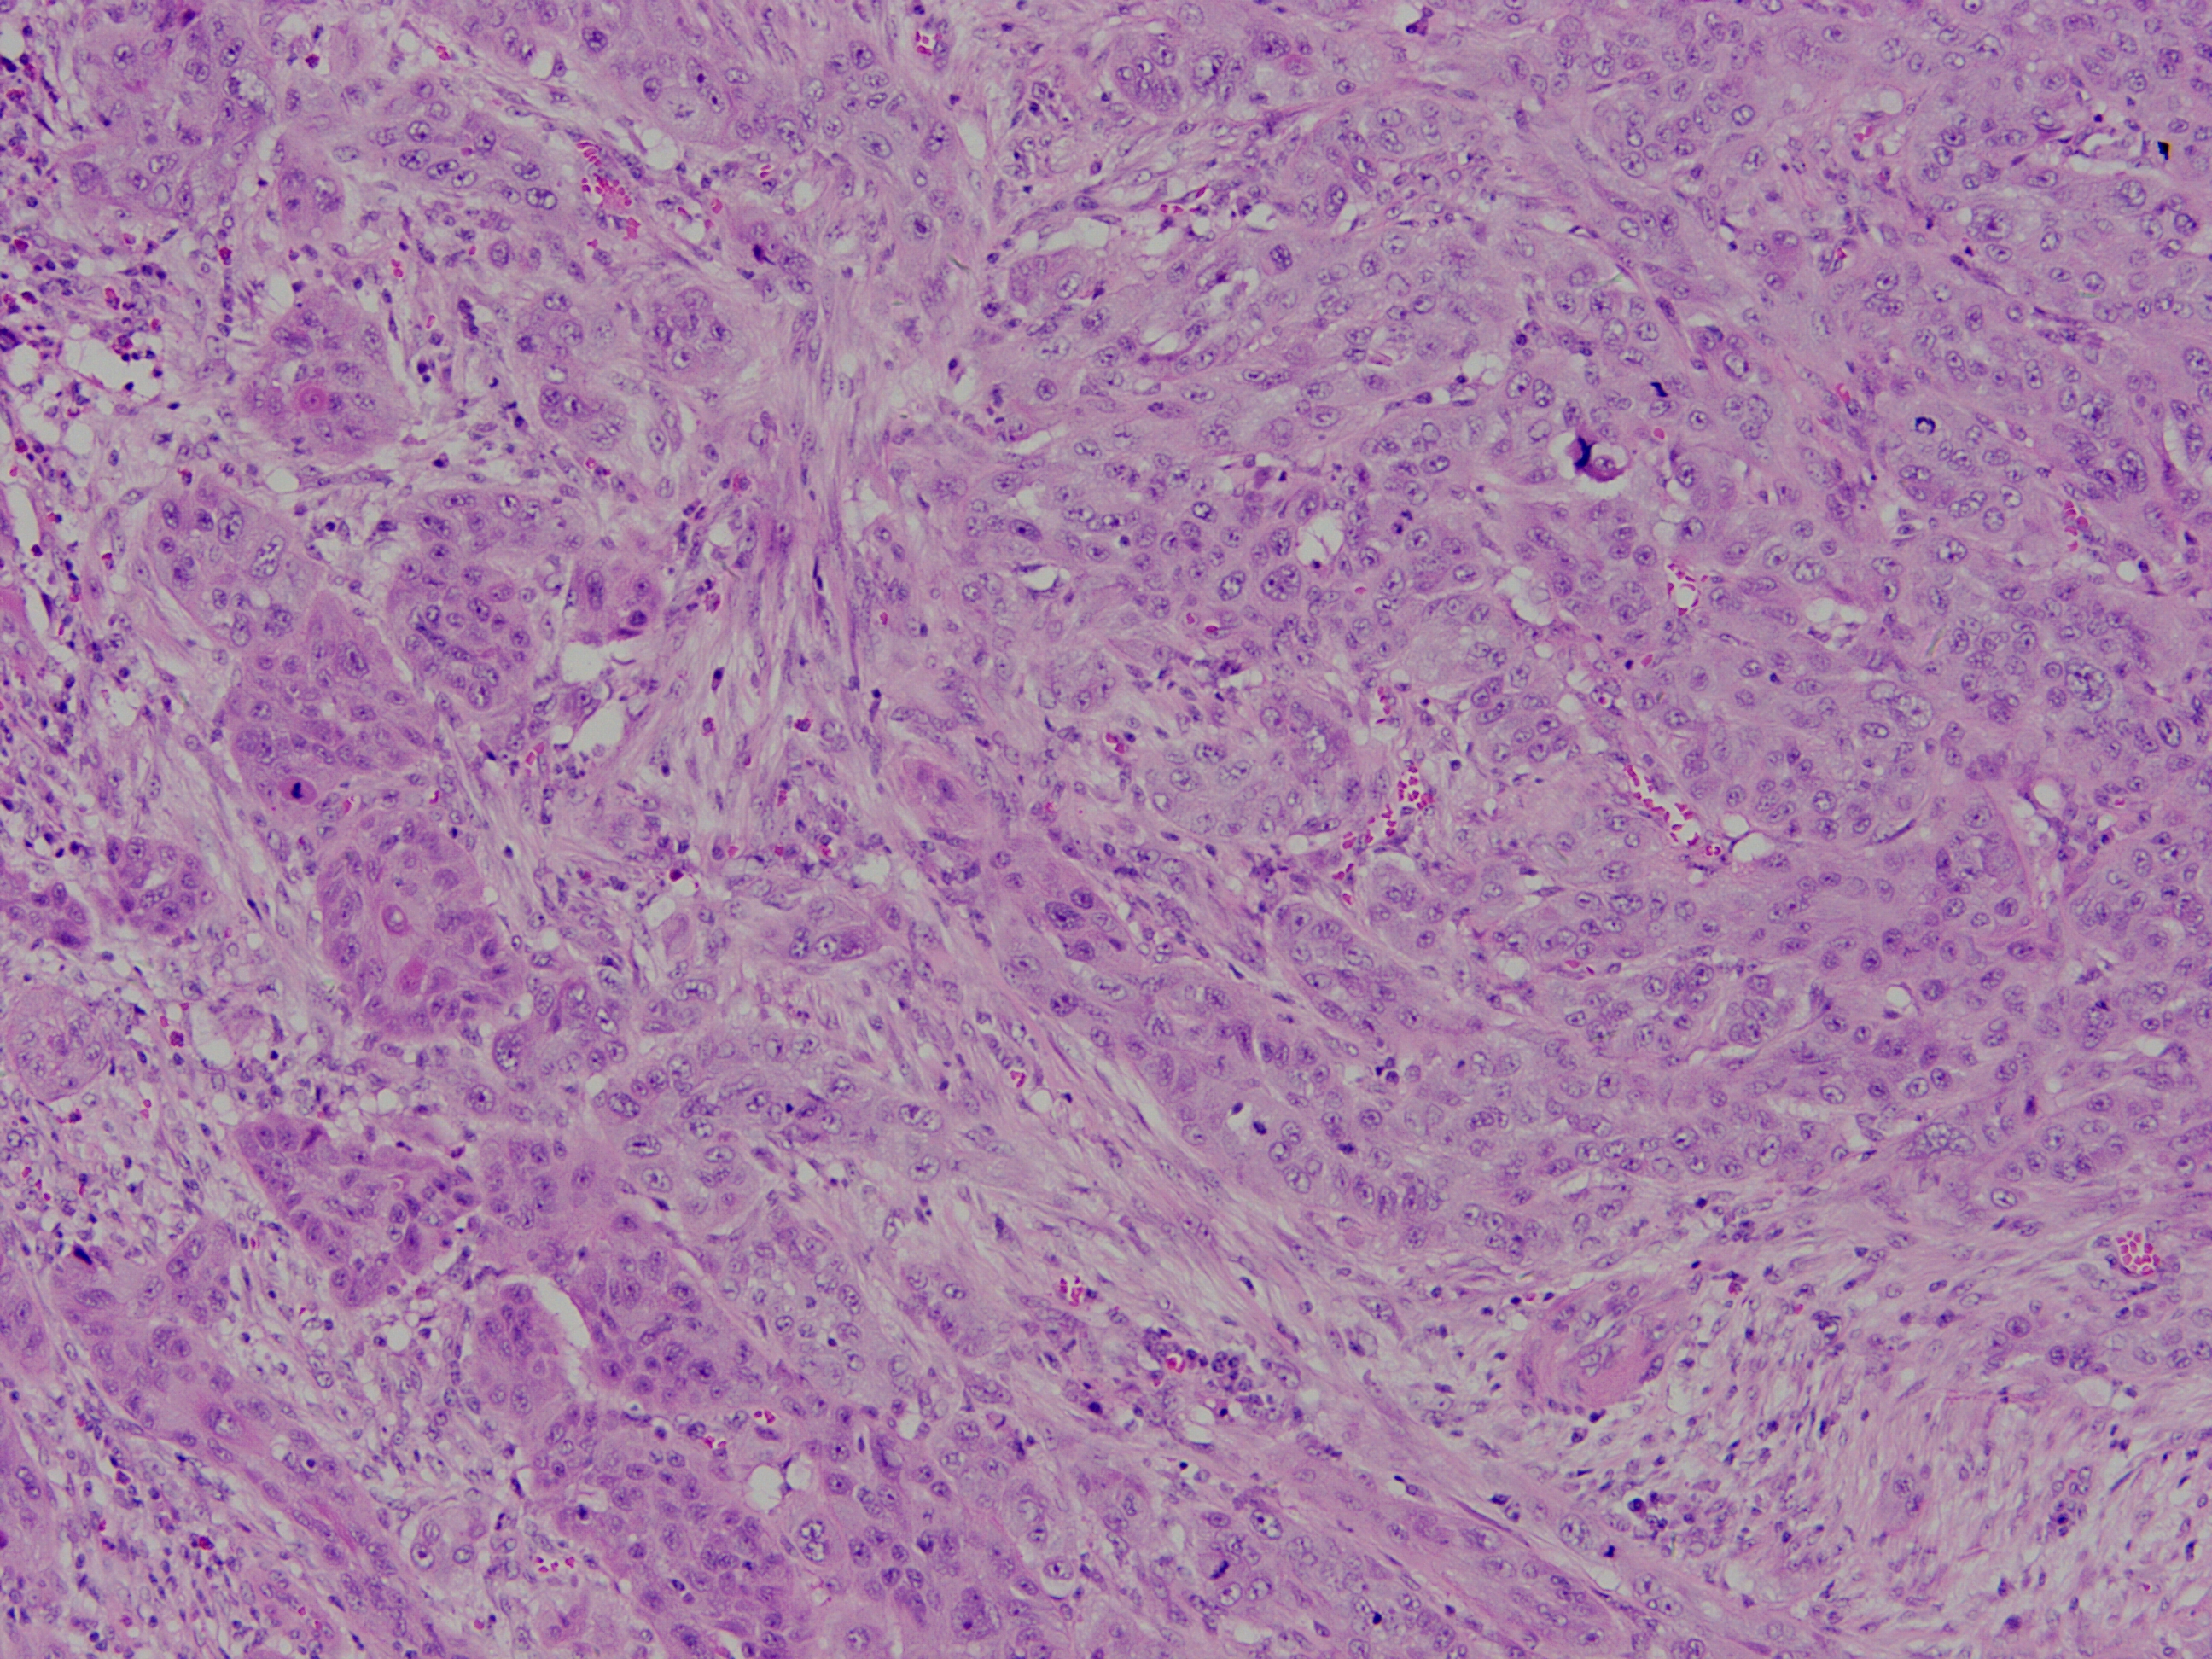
Above: total magnification 100×.
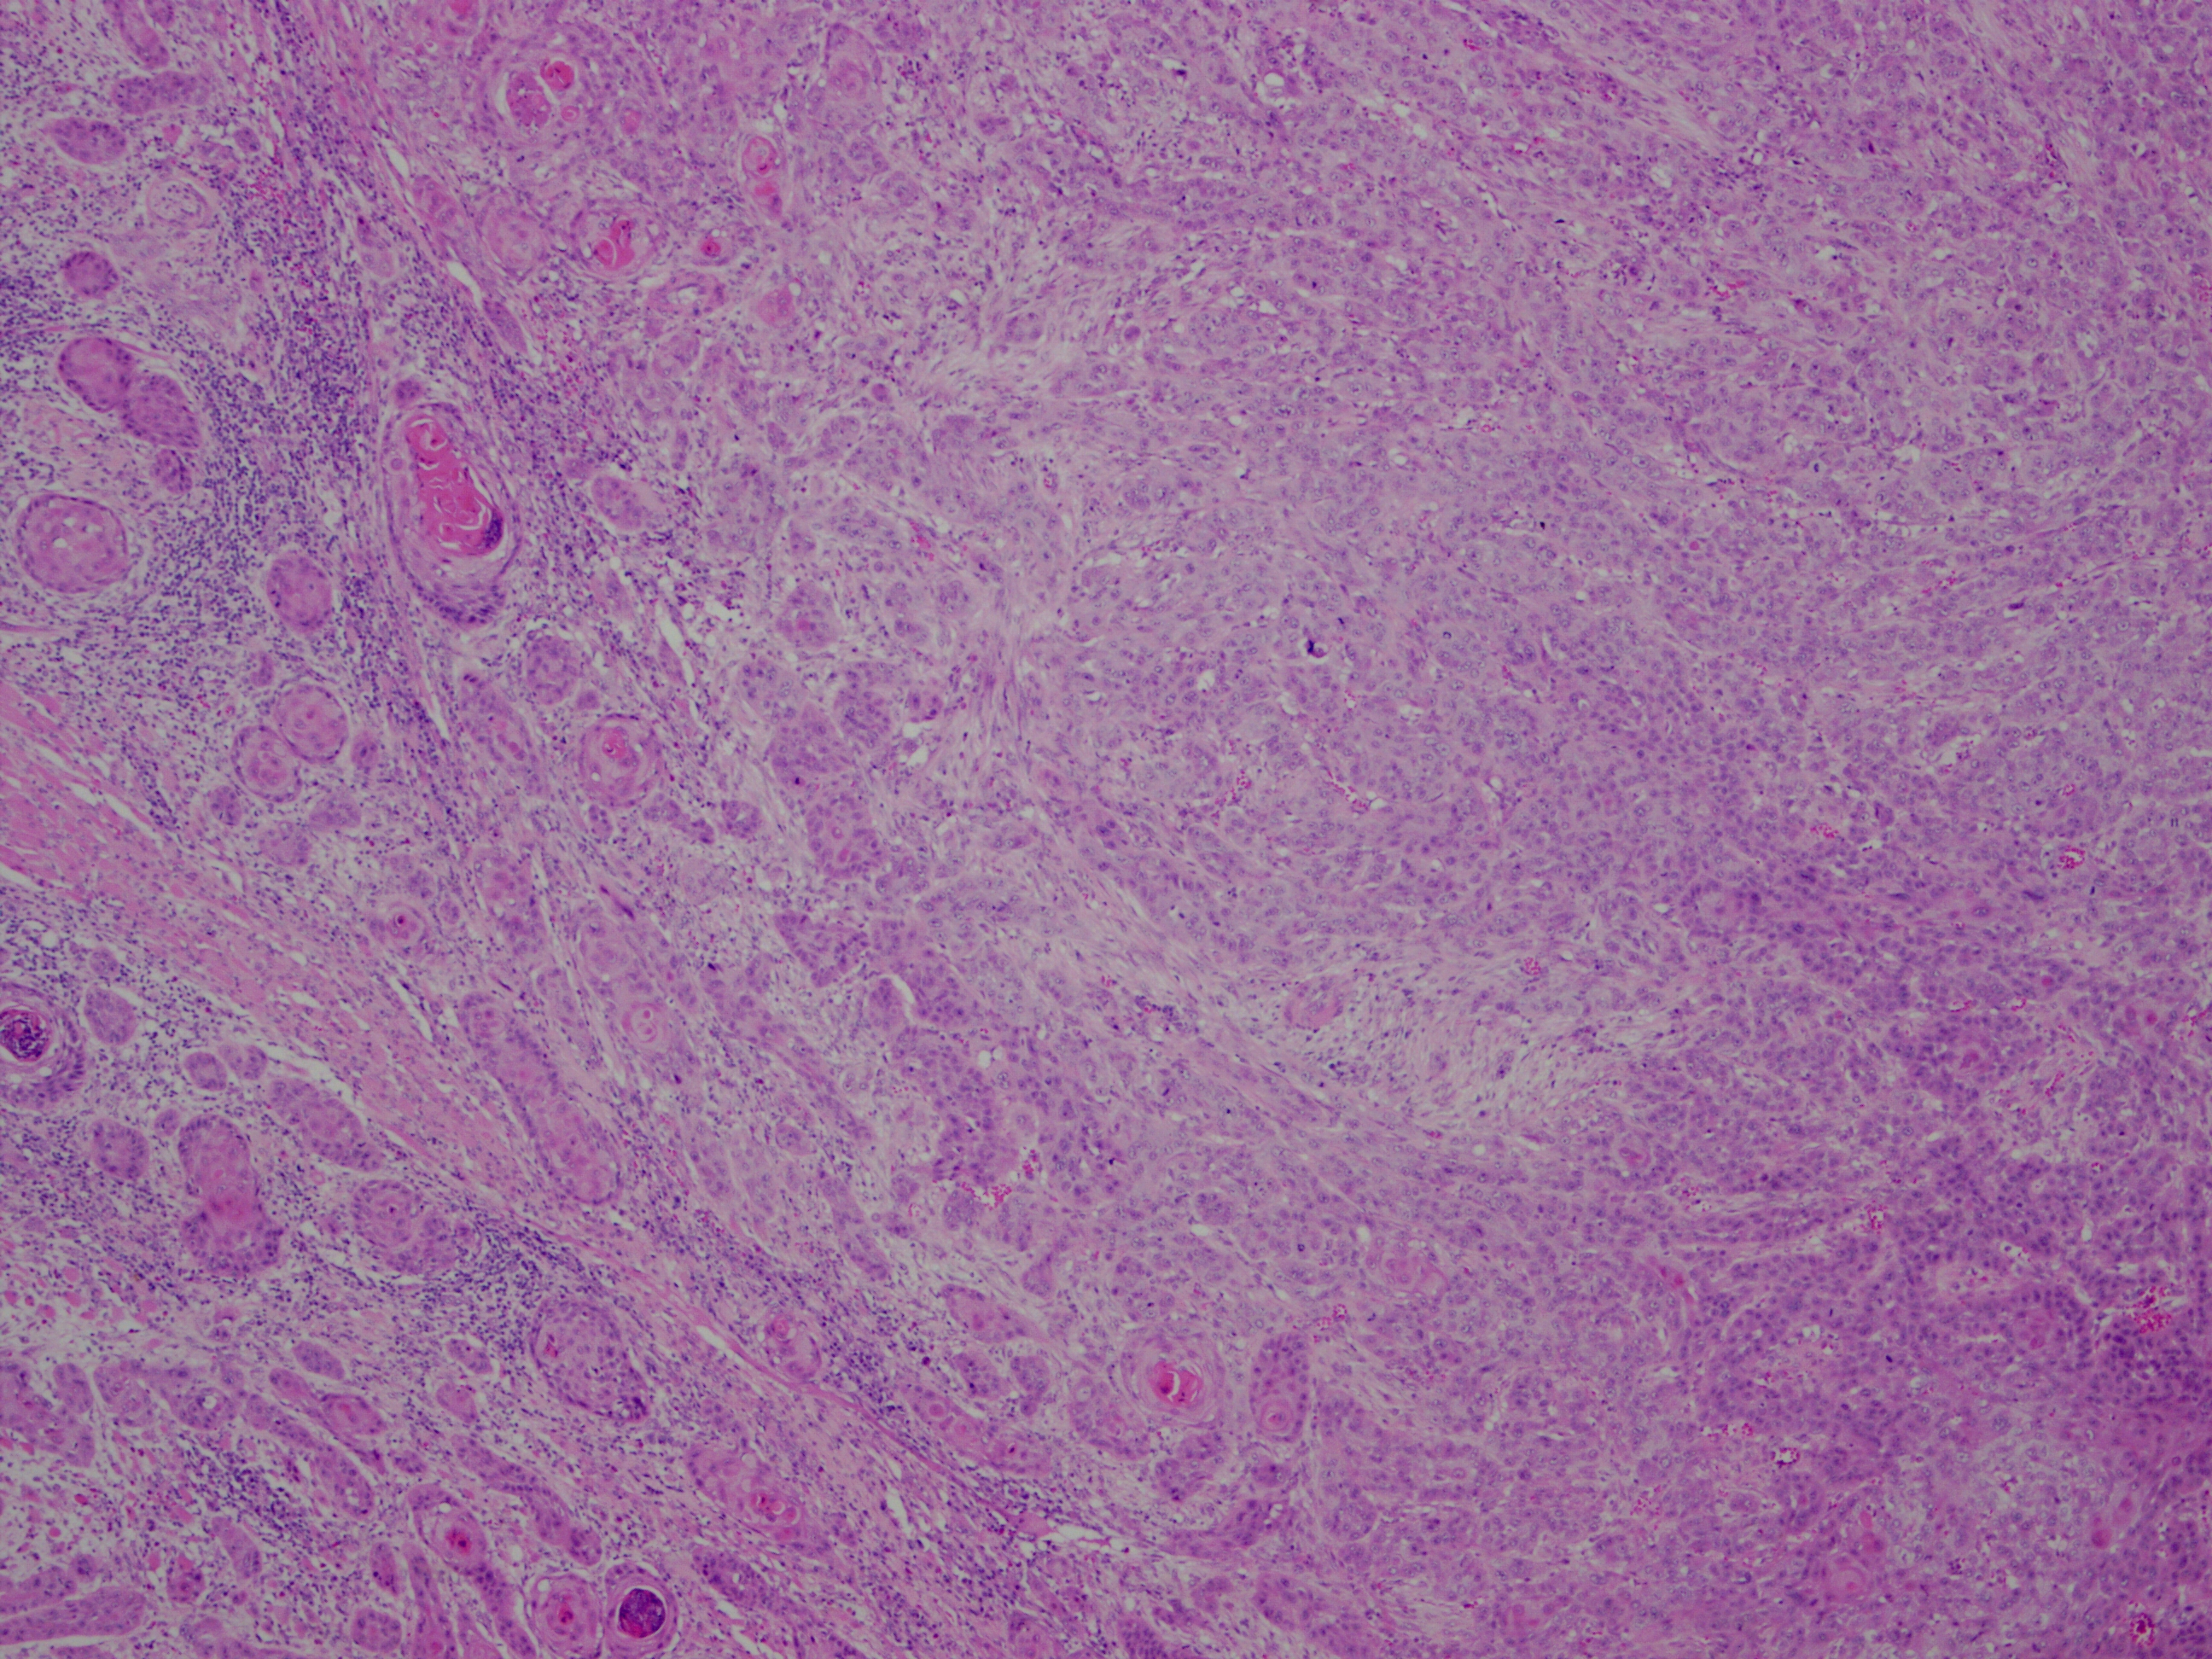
Above: total magnification 40×.
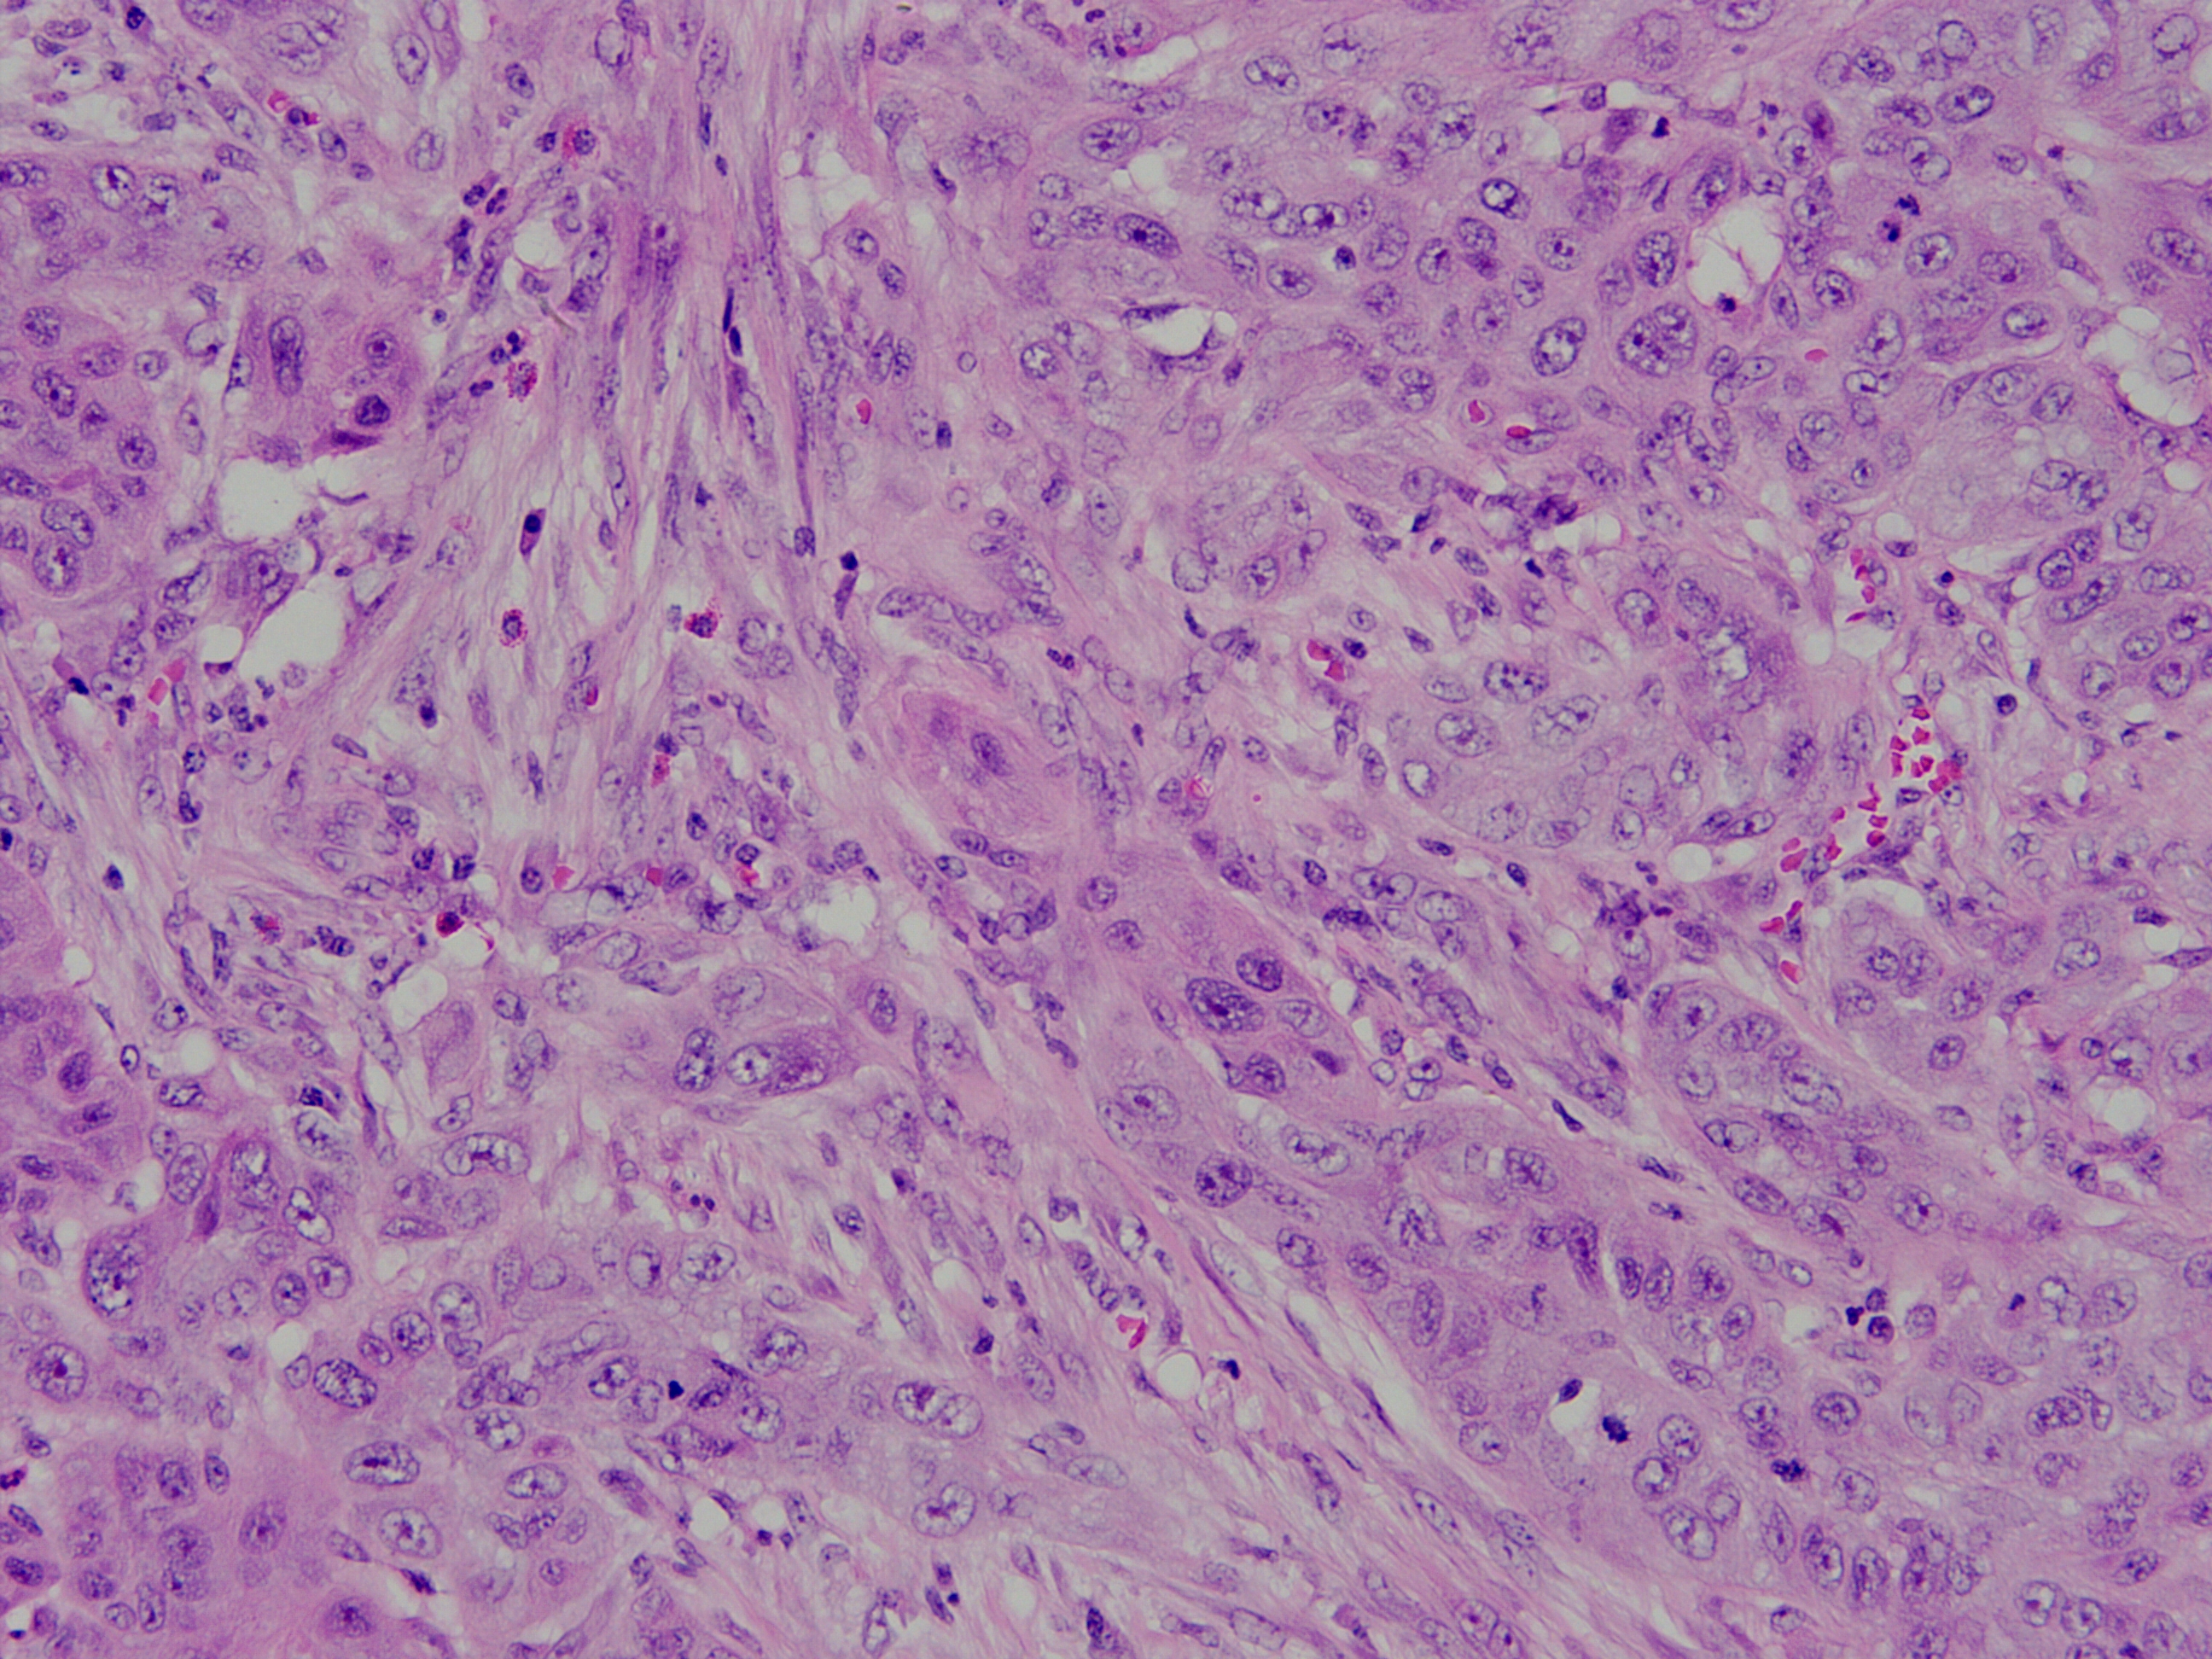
Above: total magnification 200×.
Histology of a lesion of the tongue (H&E). The pathologist photographed the central part of the tumor.
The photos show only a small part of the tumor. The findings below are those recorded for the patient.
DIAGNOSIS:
Moderately differentiated squamous cell carcinoma of the tongue.
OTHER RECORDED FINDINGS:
The record also documents perineural invasion. There is no record of intravascular tumor emboli or metastasis to head and neck lymph nodes. The resection margin was recorded as clear of tumor.